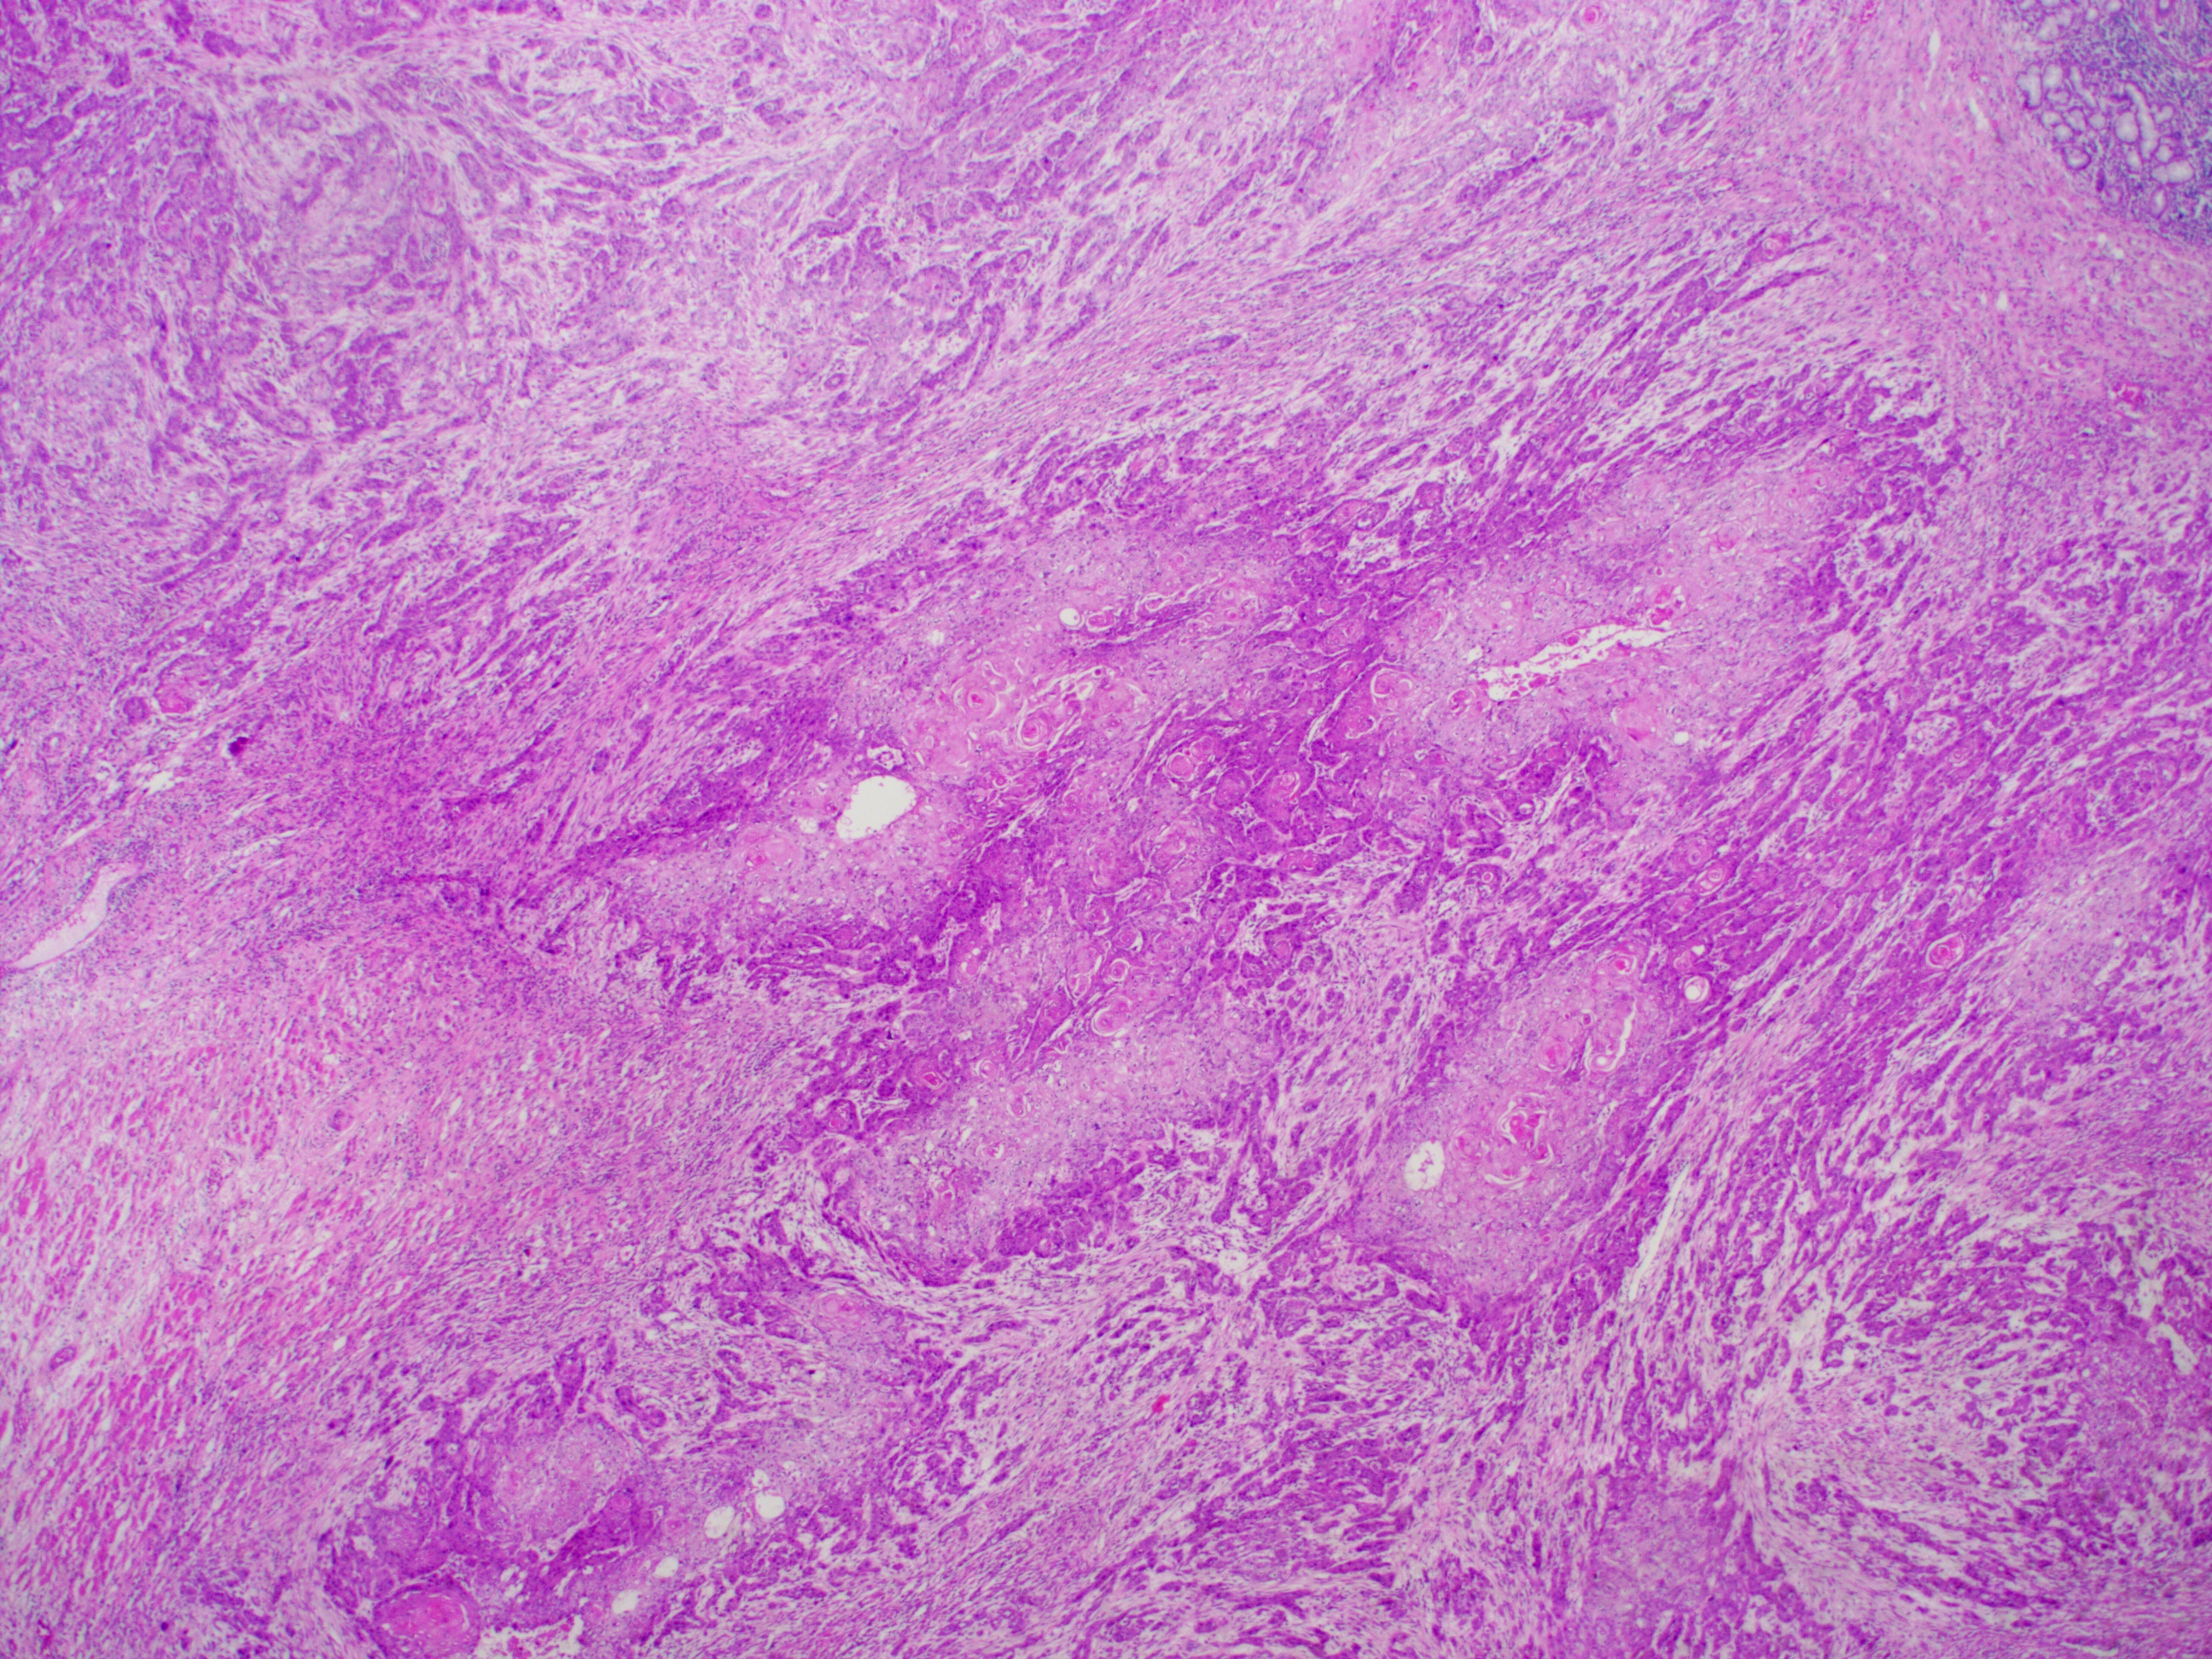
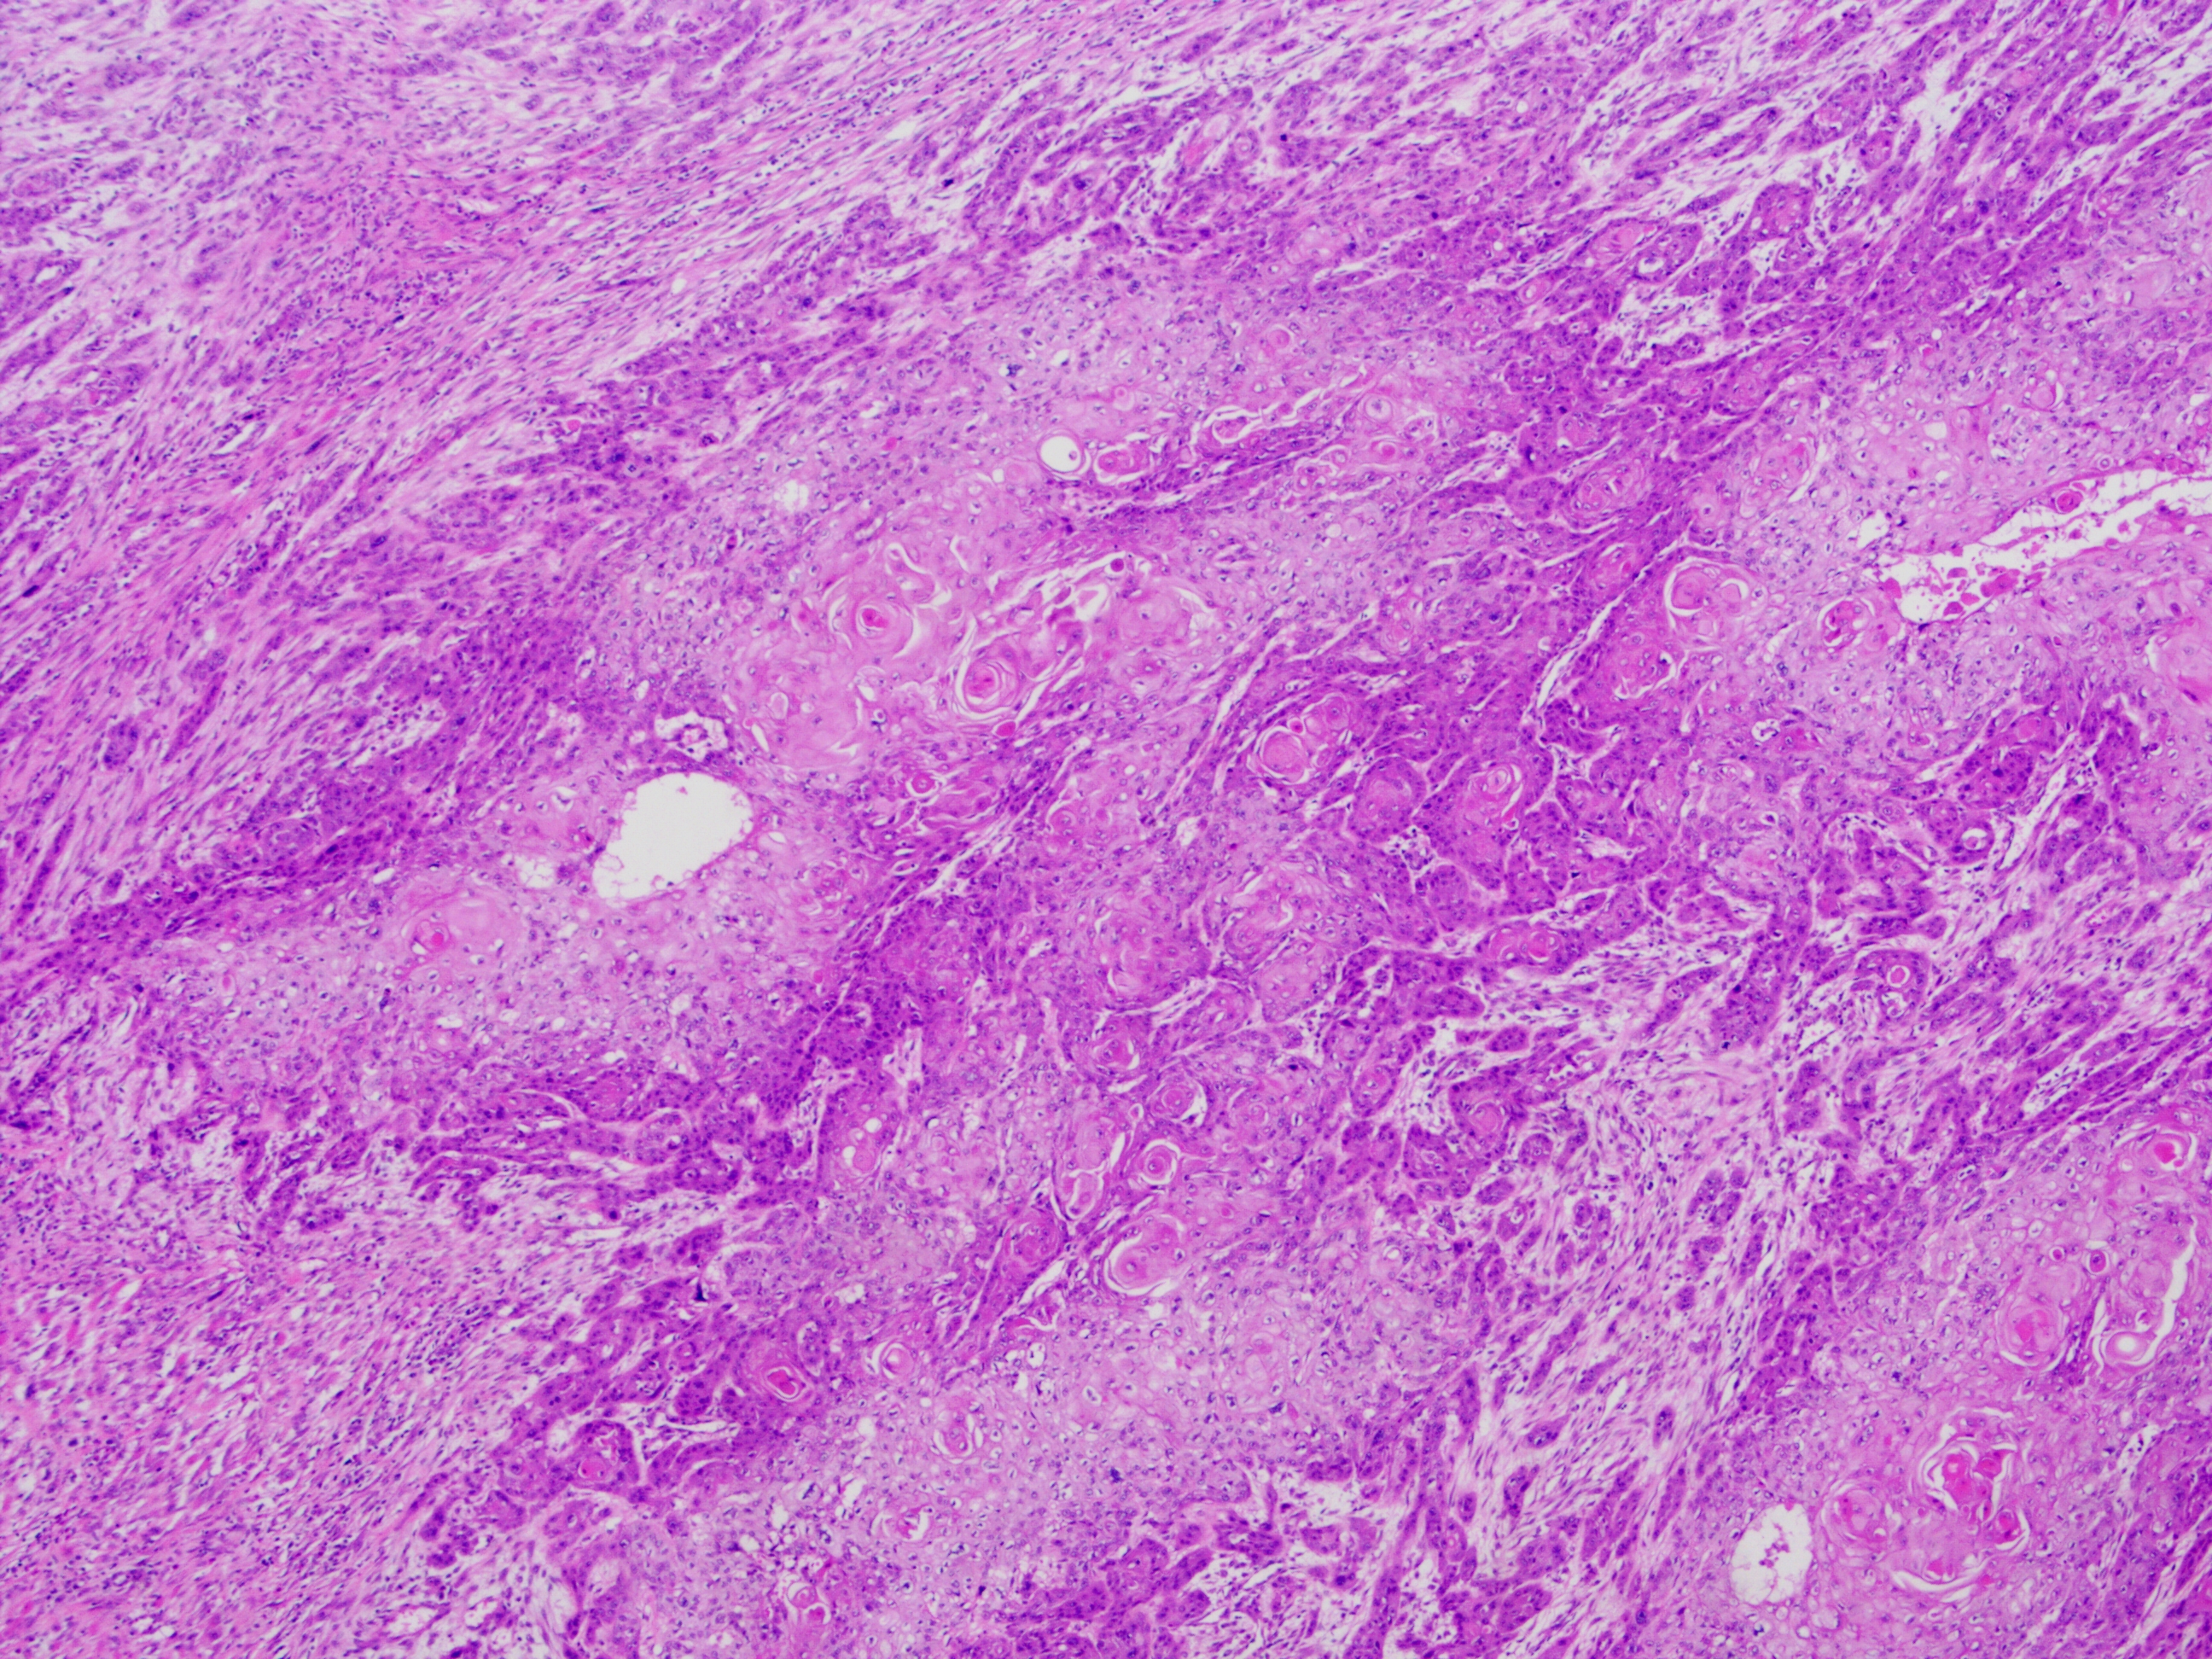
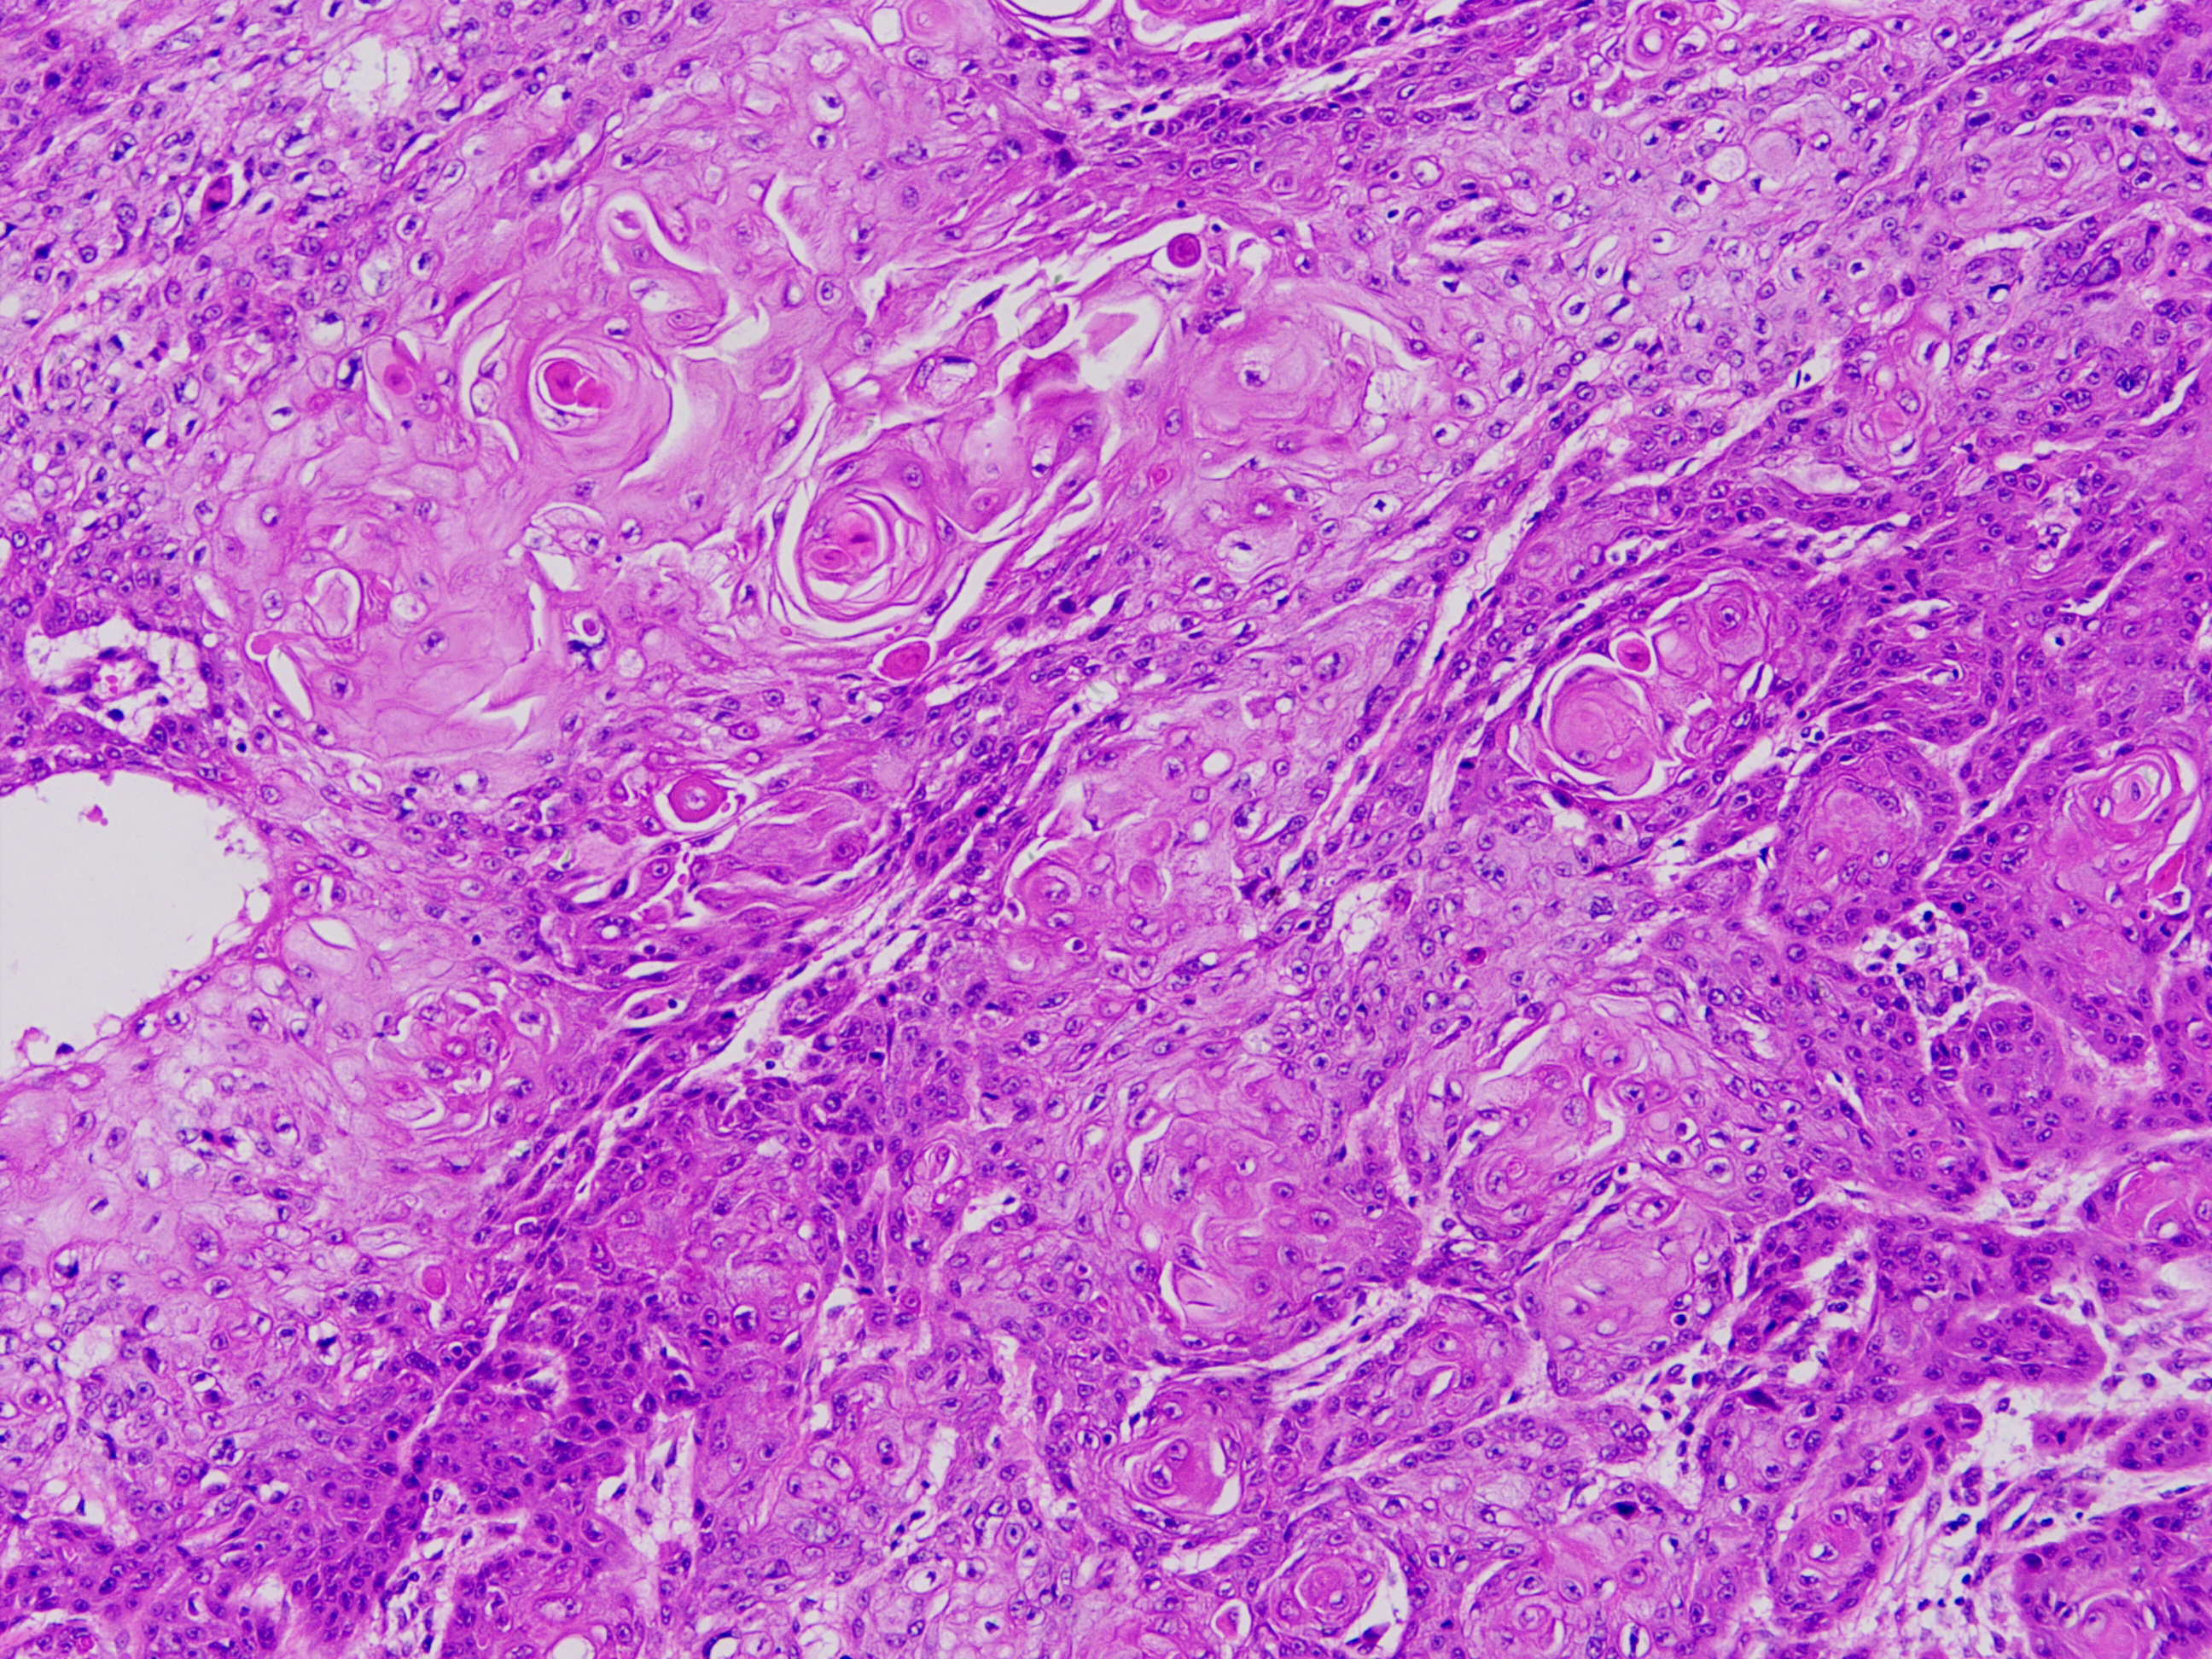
H&E-stained tissue from a patient who had surgery for a lesion of the tongue. The photos show the lesion at total magnifications of 20×, 40× and 100×, in that order.
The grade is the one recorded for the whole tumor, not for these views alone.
Diagnosis: oral squamous cell carcinoma
Histologic grade: moderately differentiated